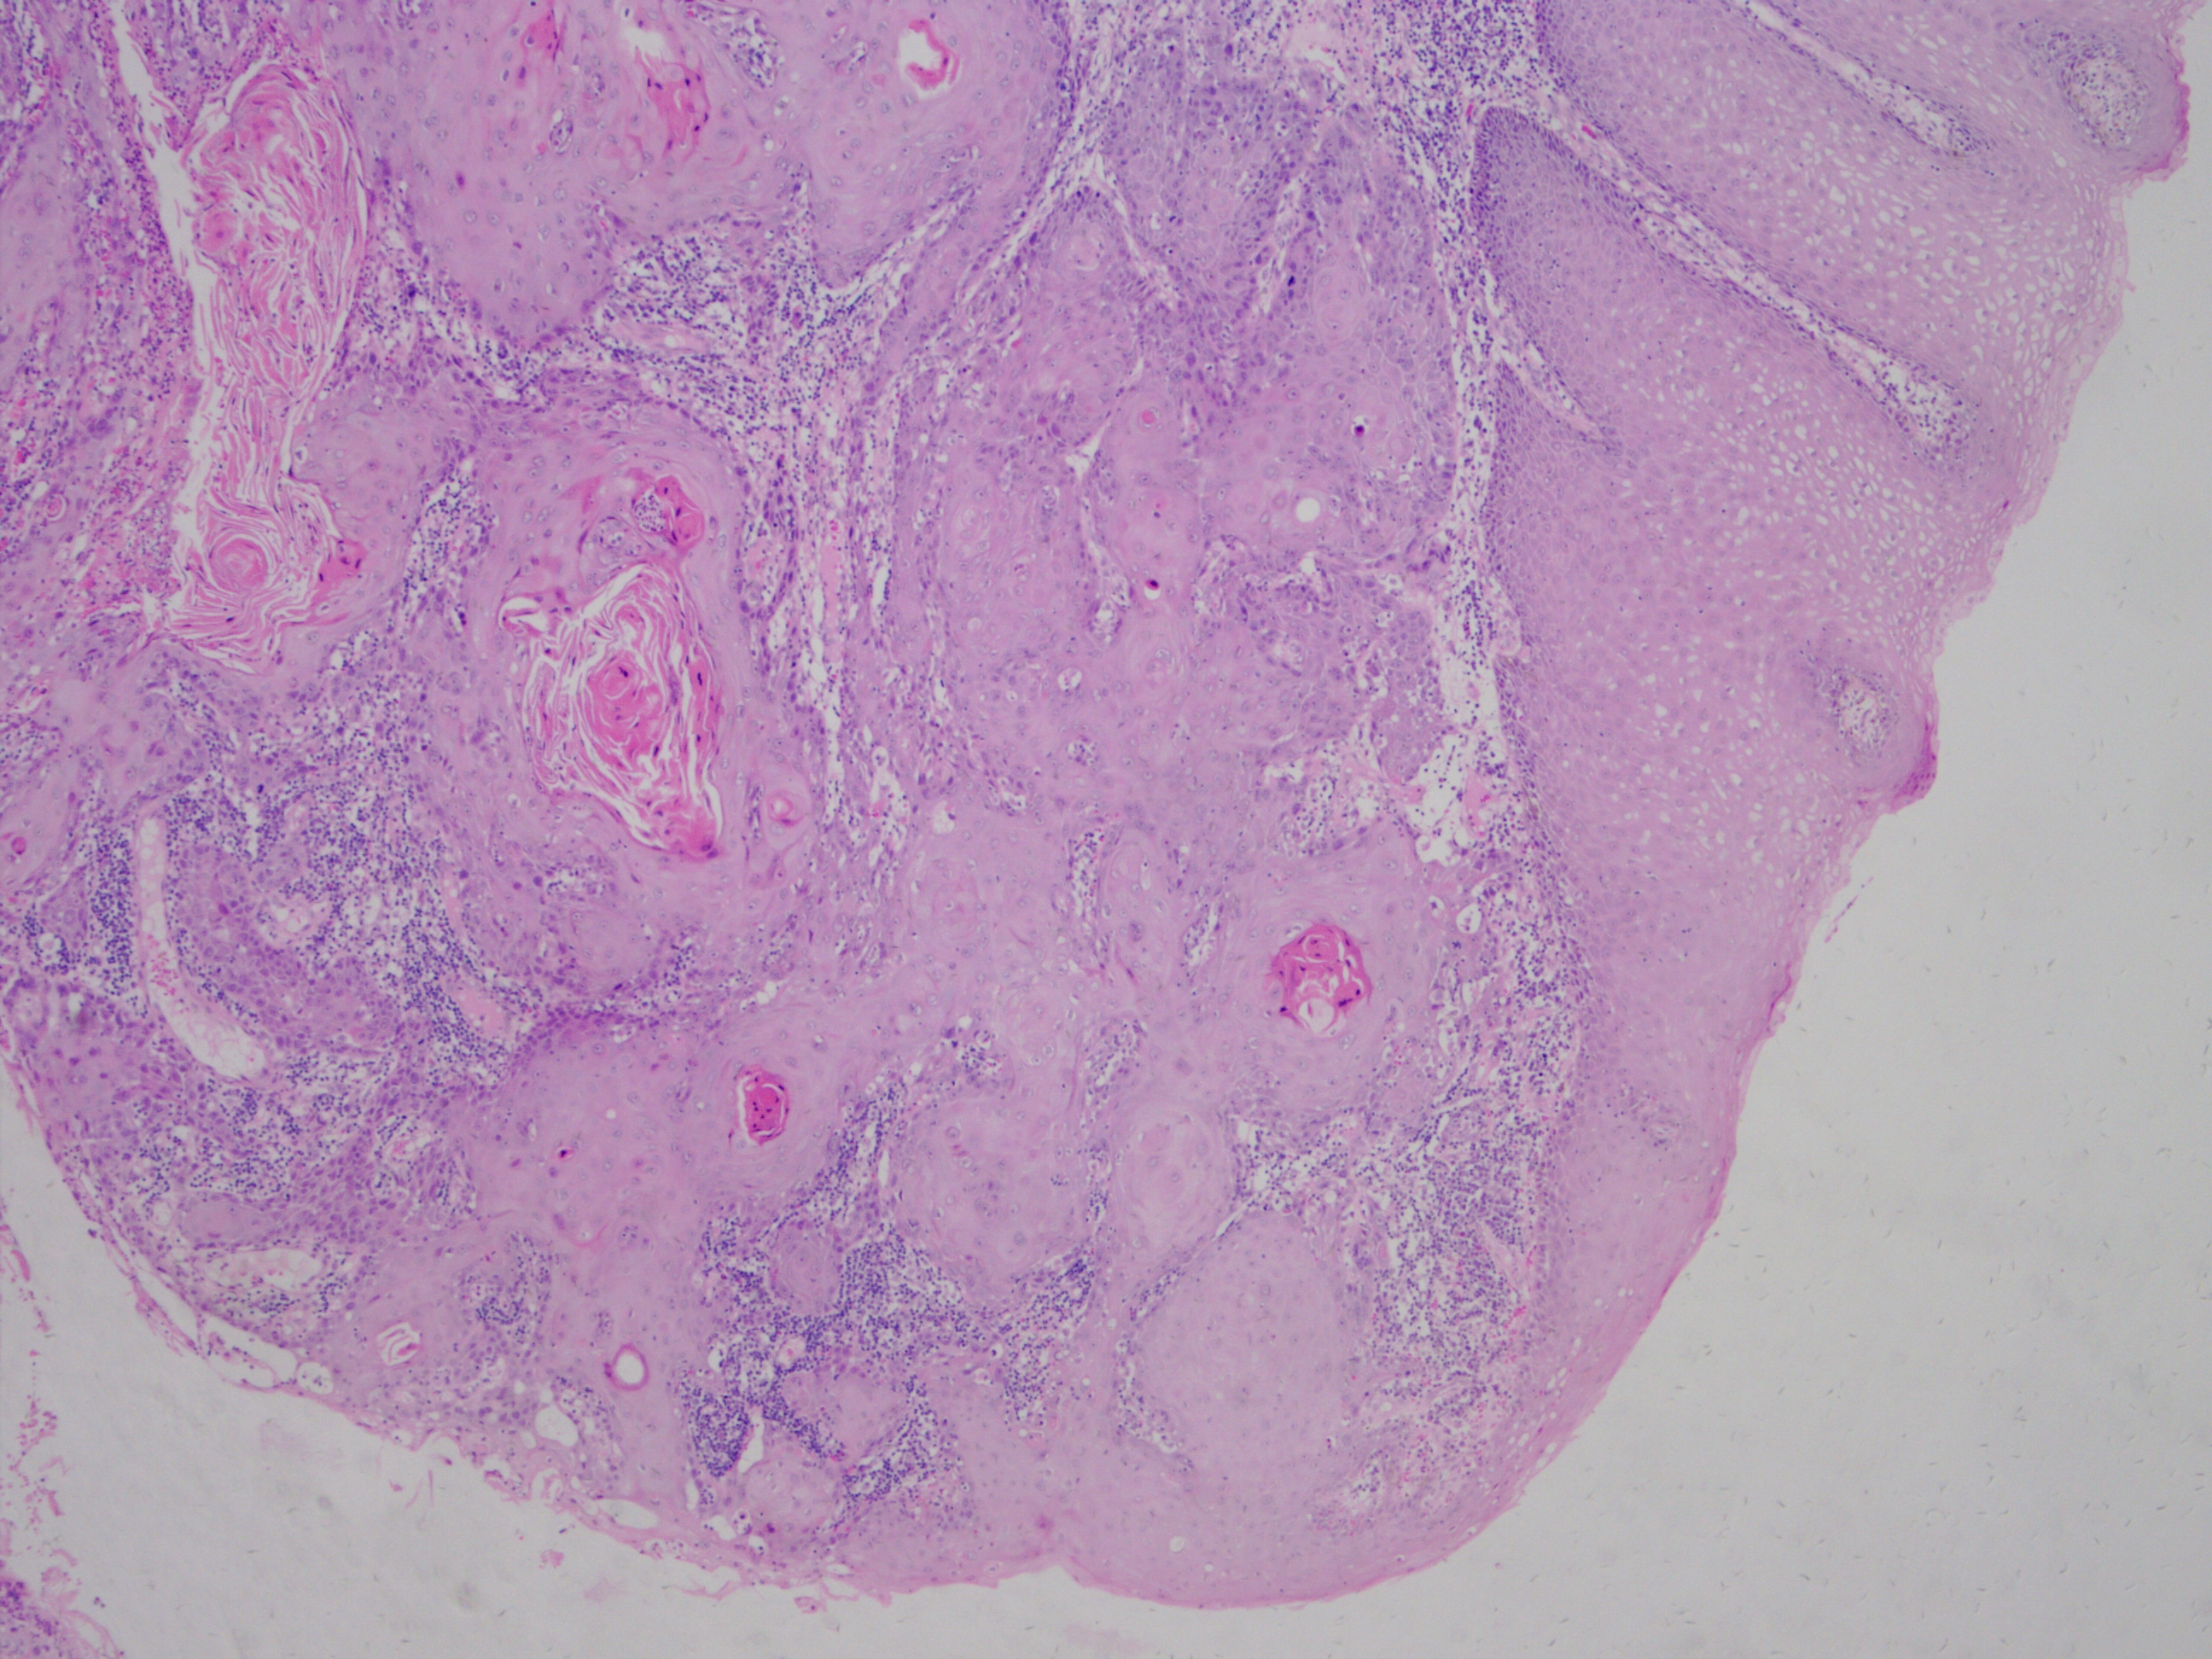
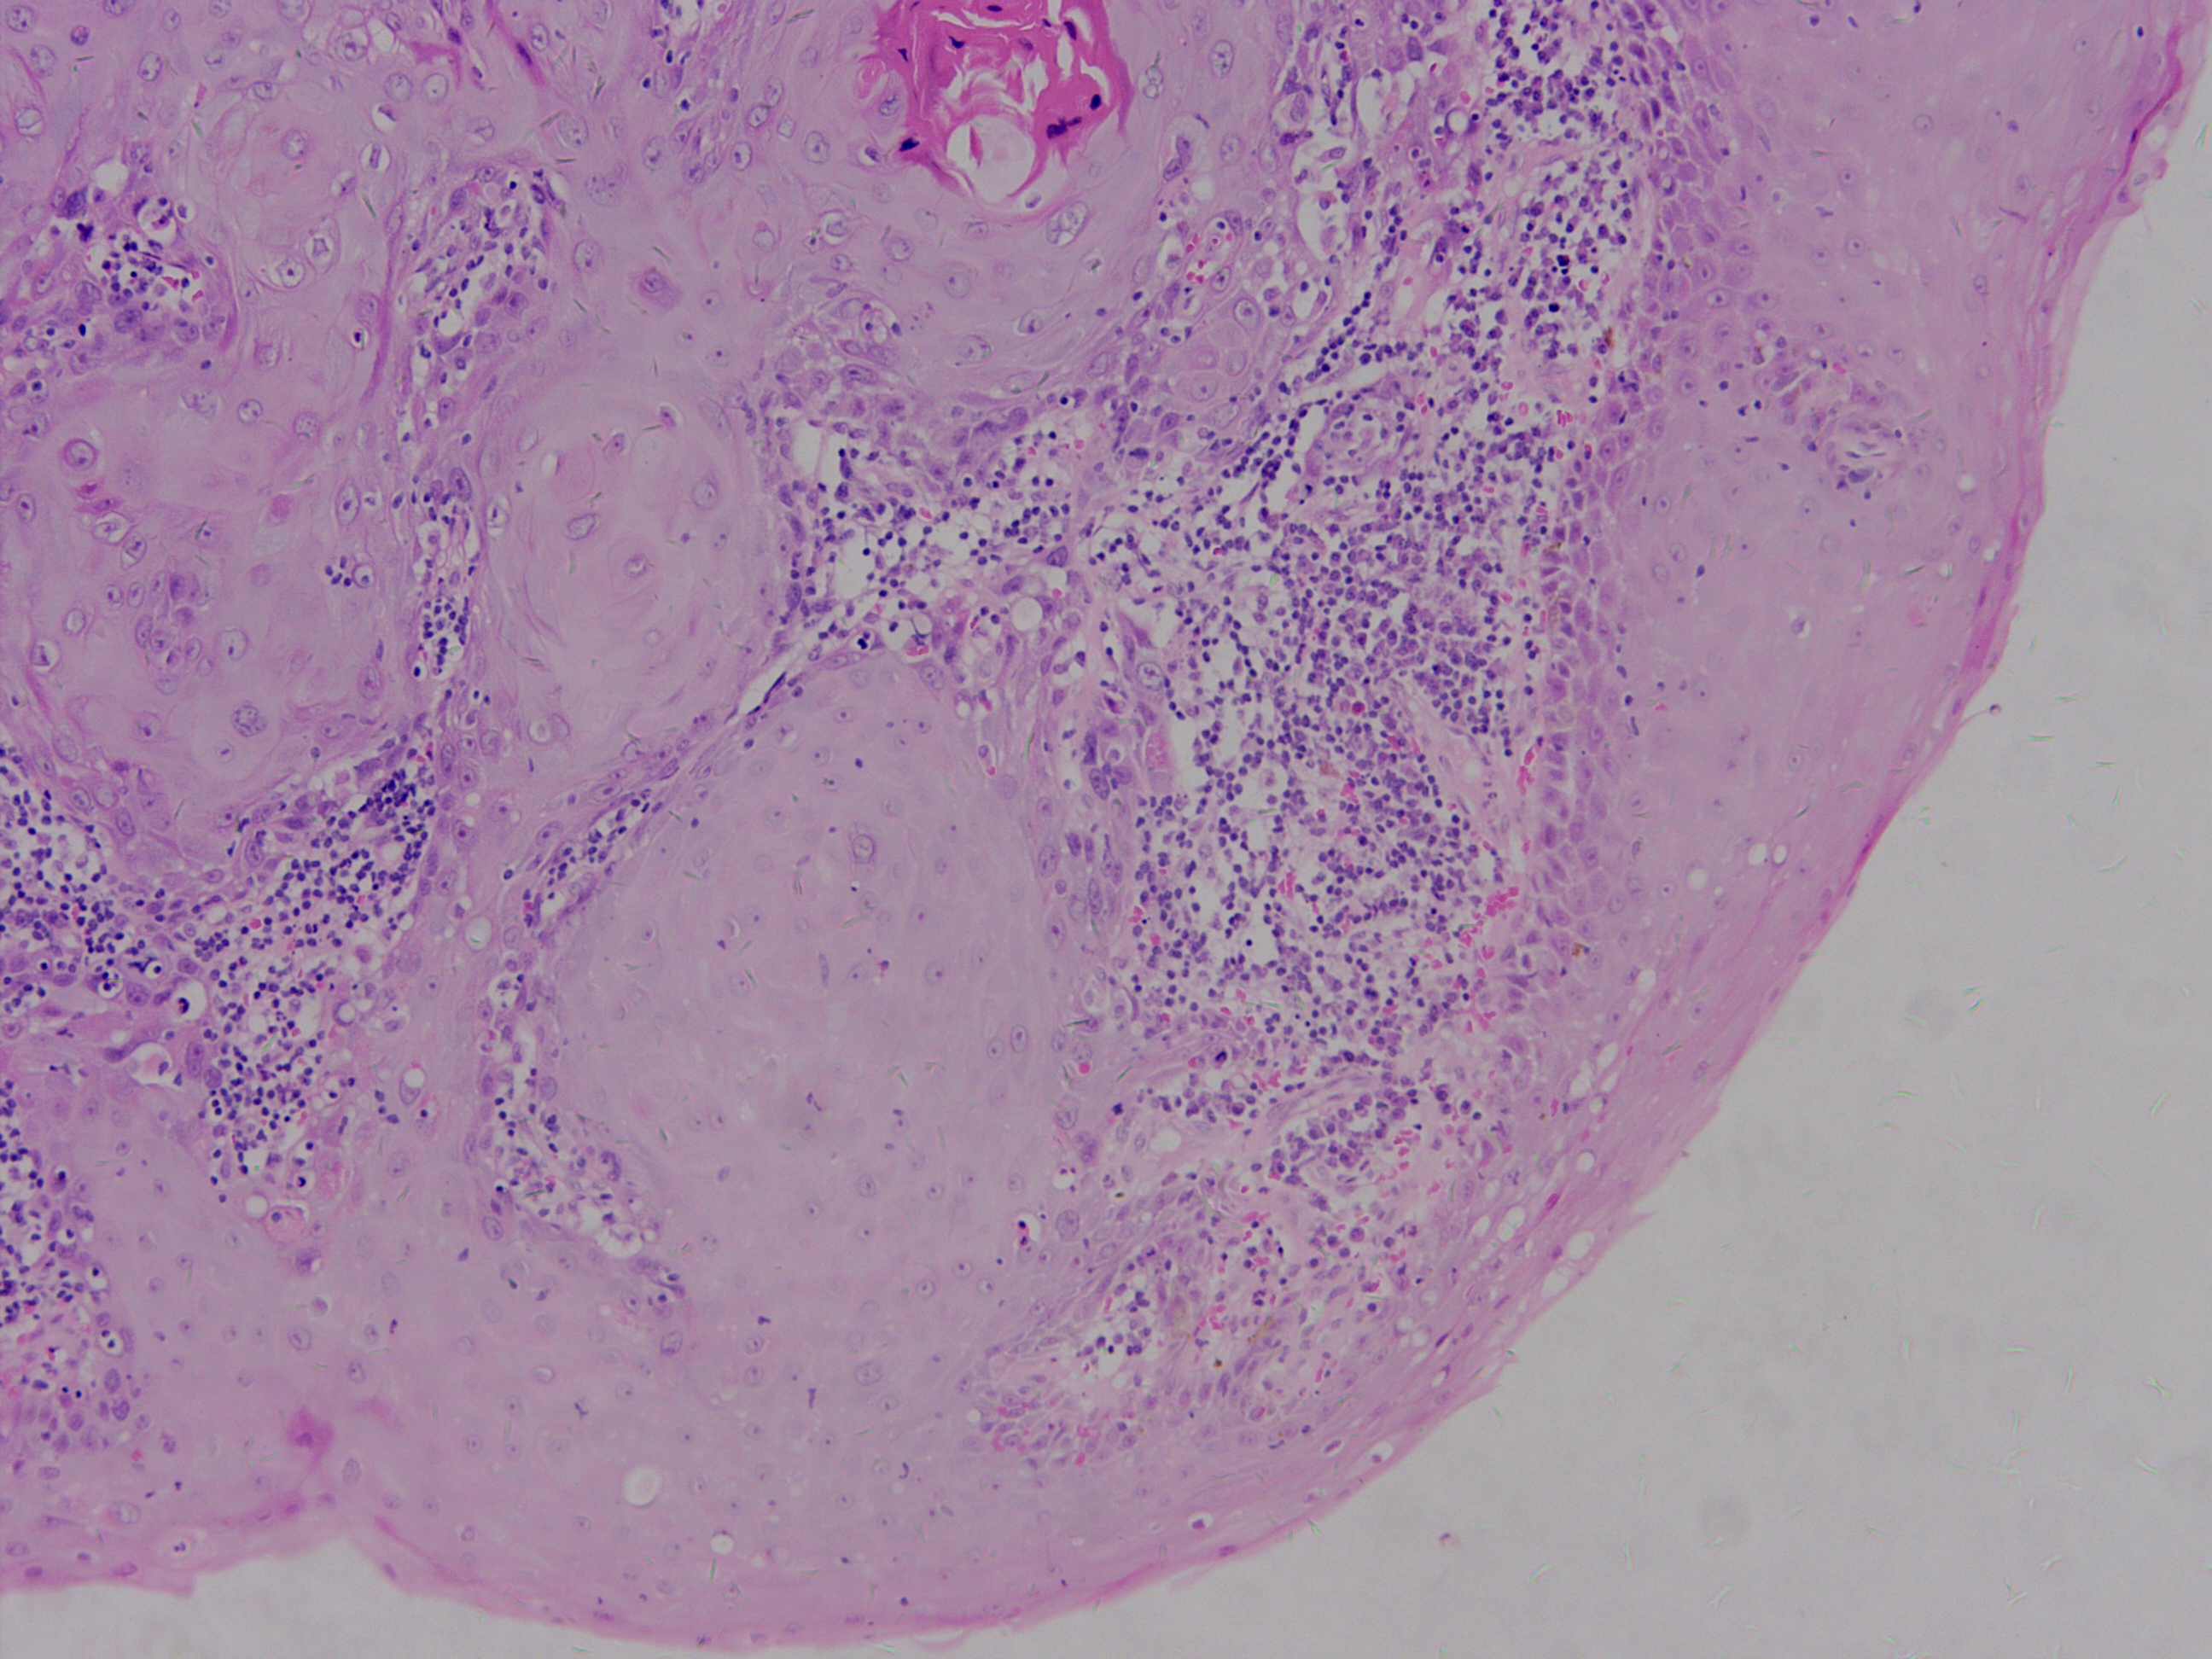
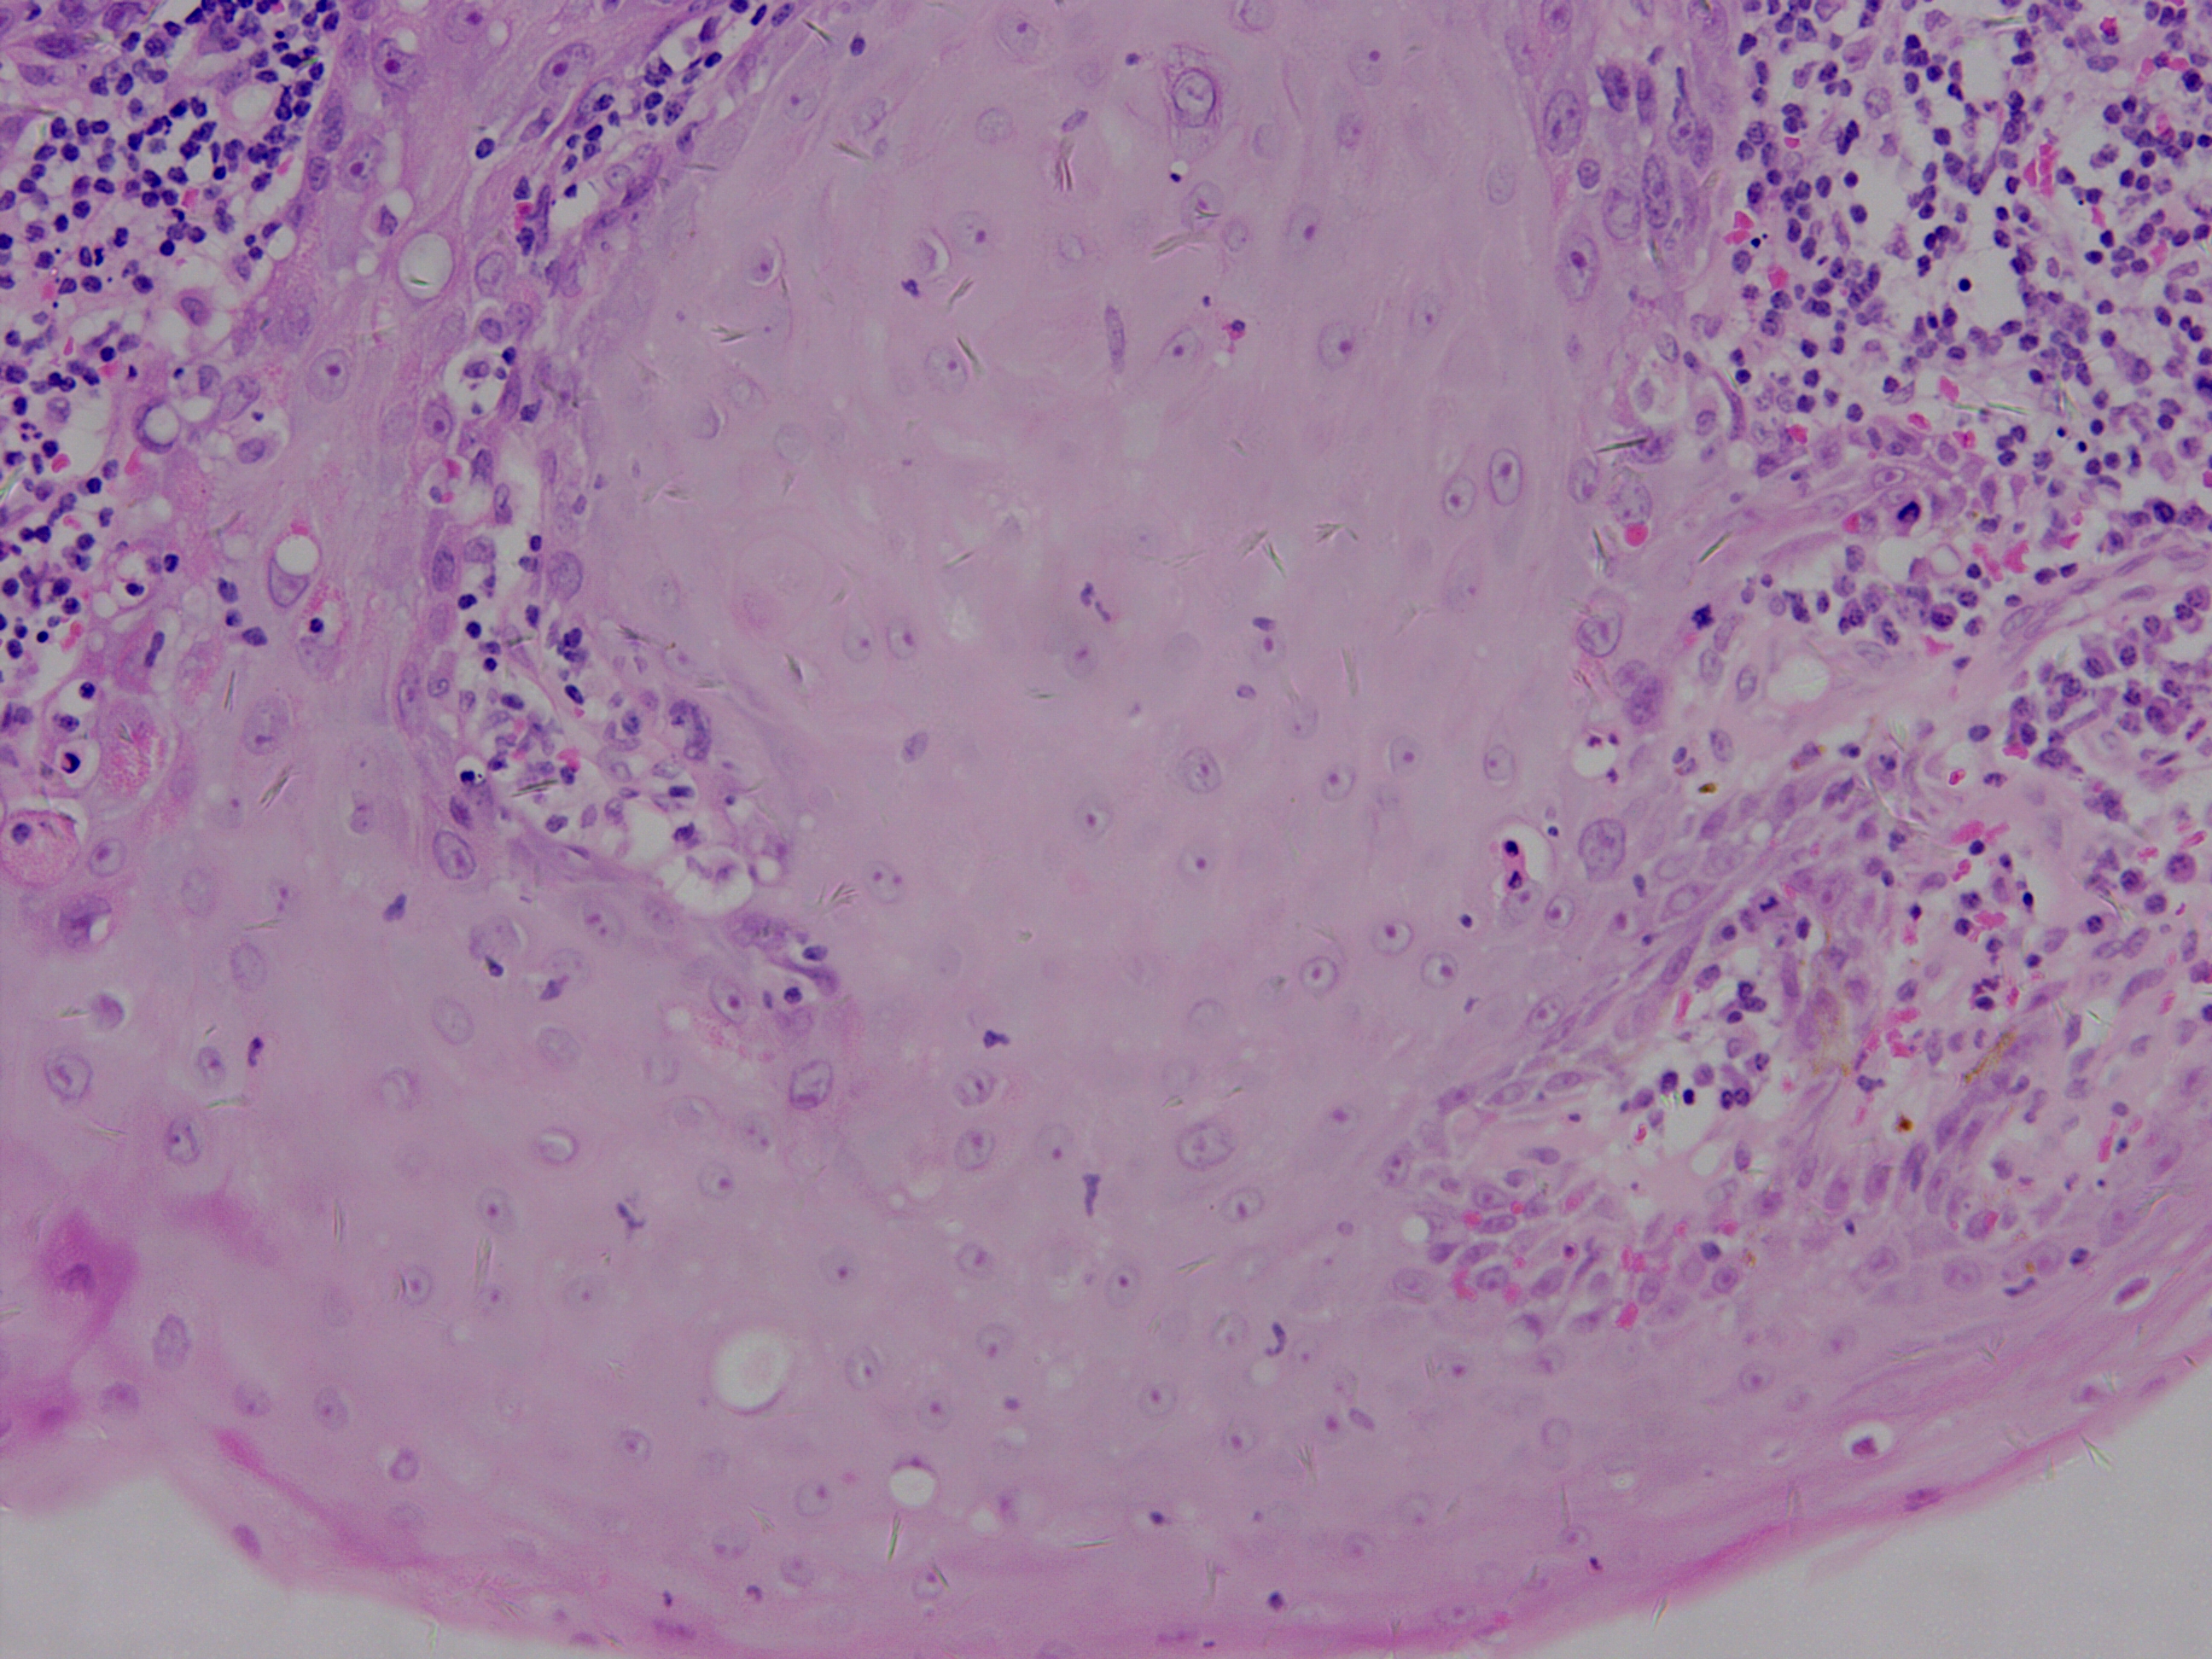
H&E-stained tissue from a patient who had surgery for a lesion of the inner cheek. The photos show the lesion using 4x, 10x and 20x objectives, in that order.
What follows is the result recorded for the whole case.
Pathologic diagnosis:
Moderately differentiated squamous cell carcinoma of the inner cheek.